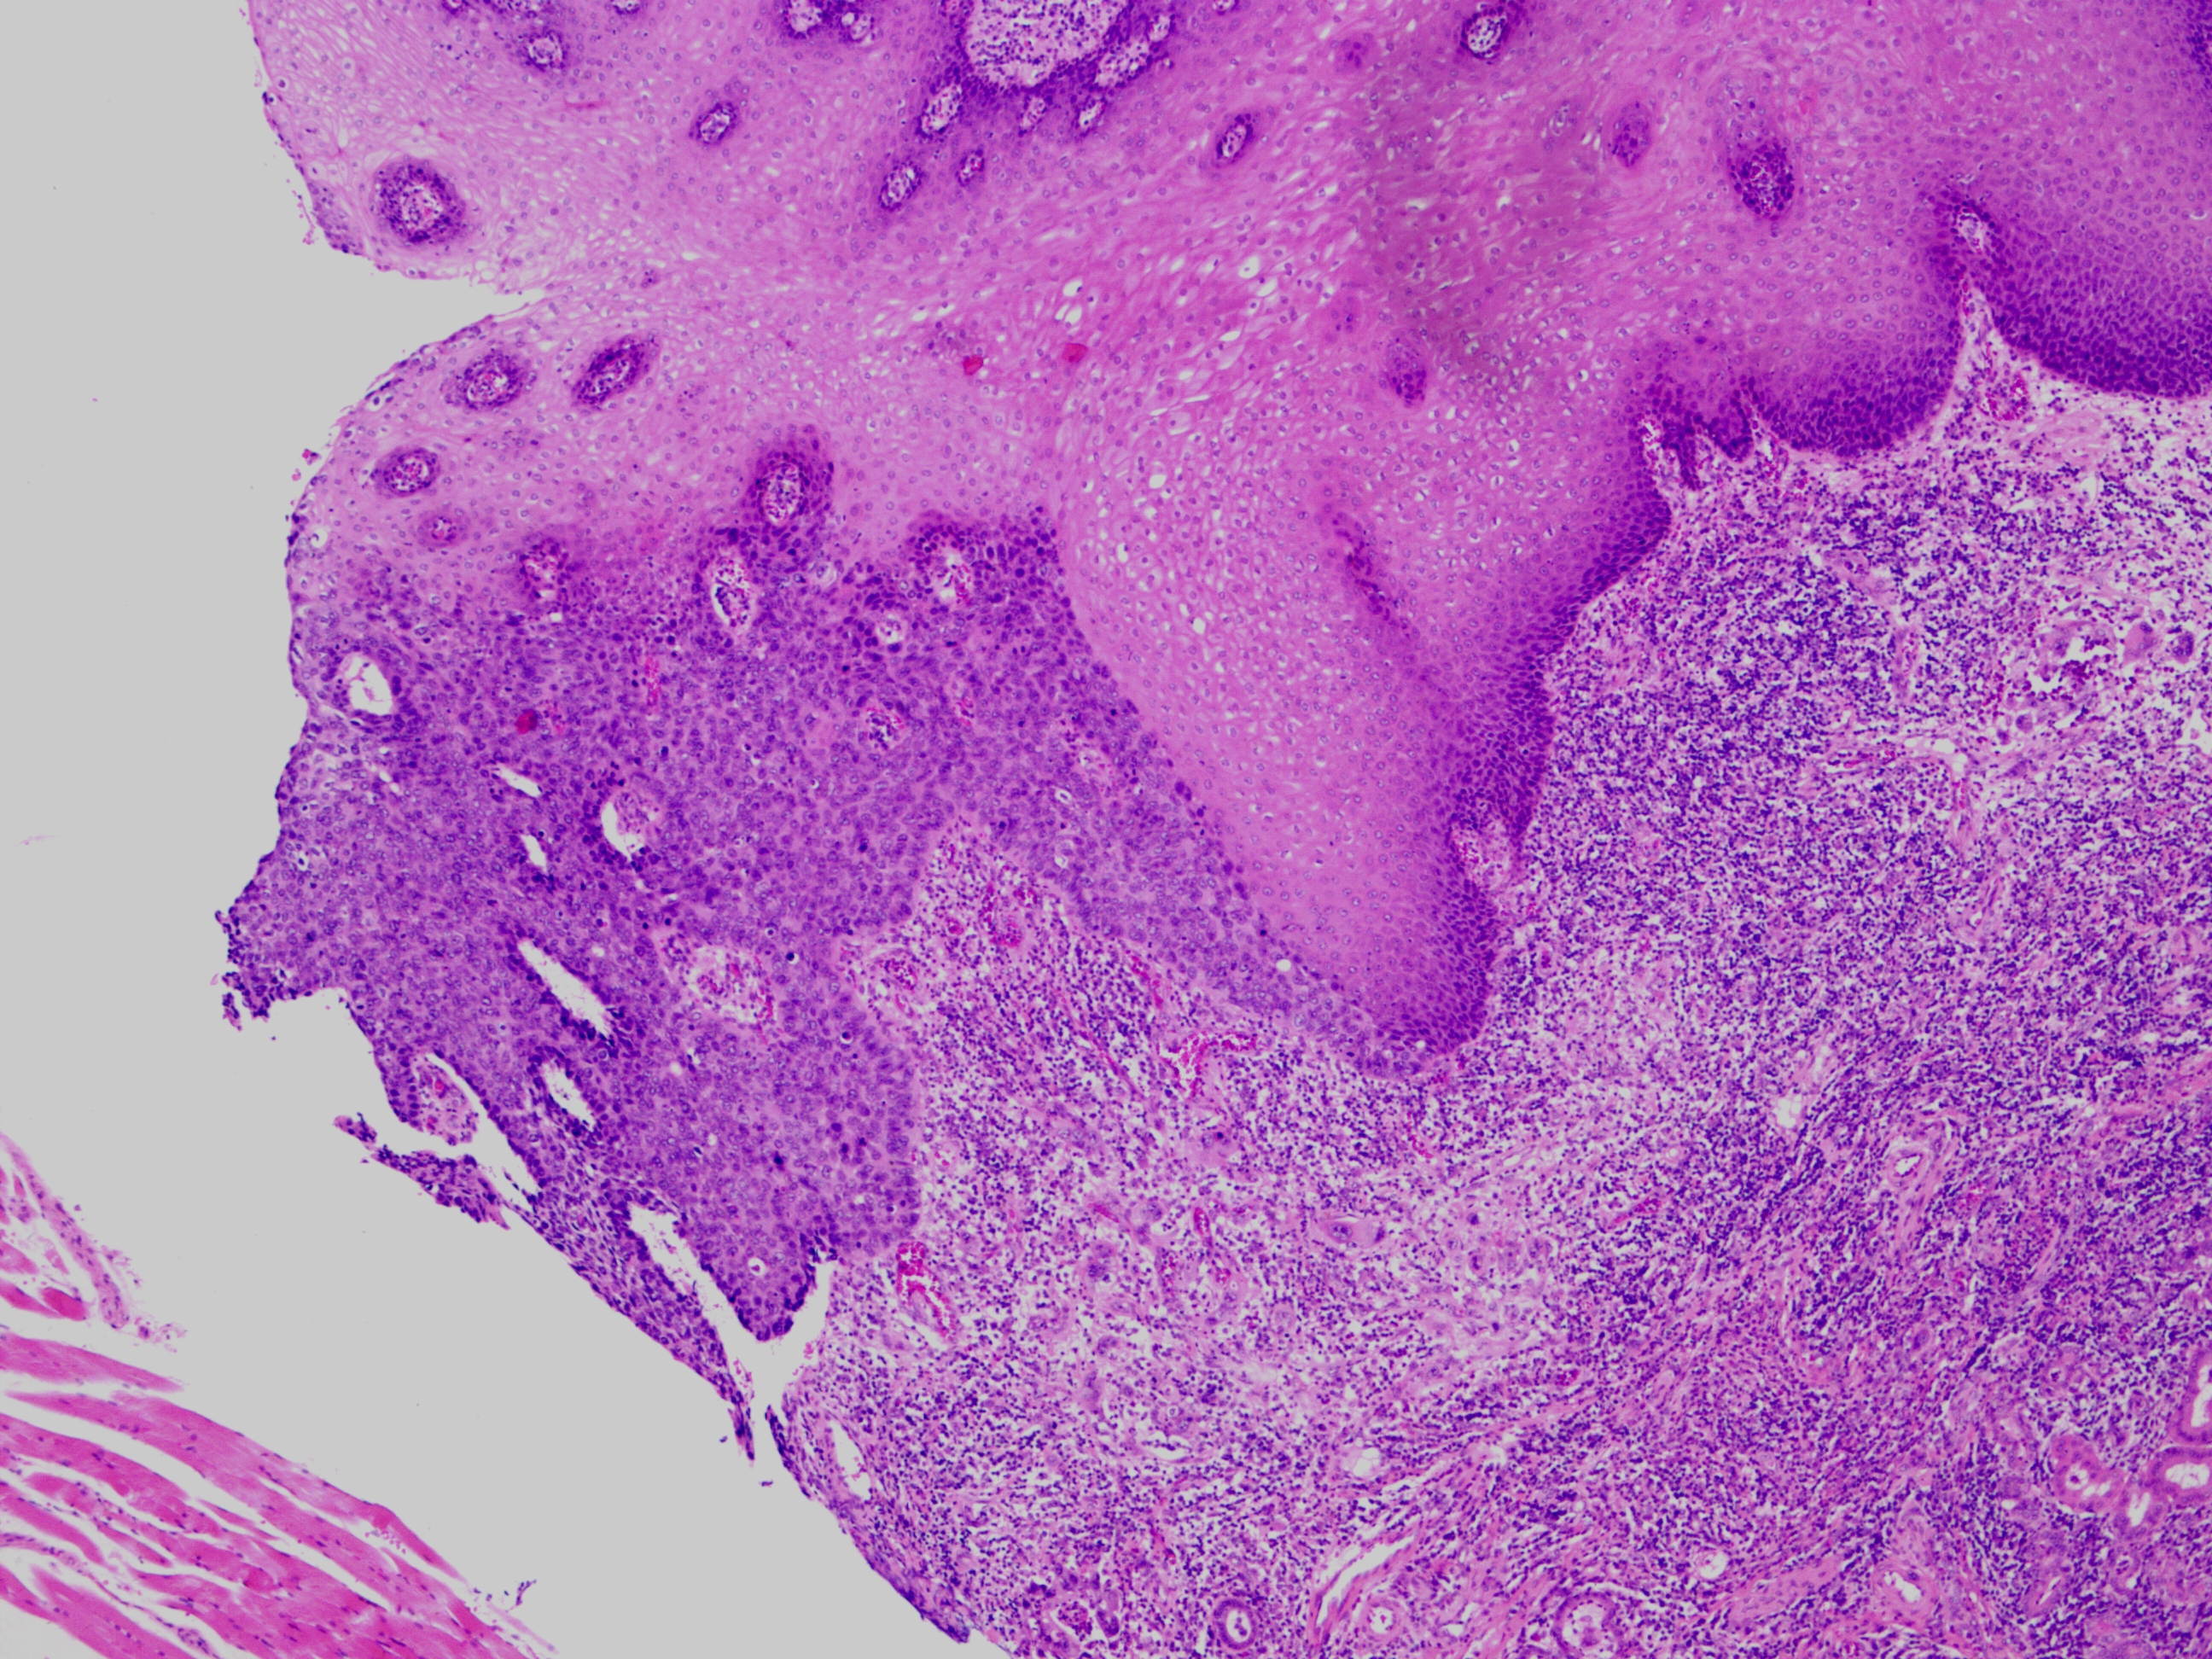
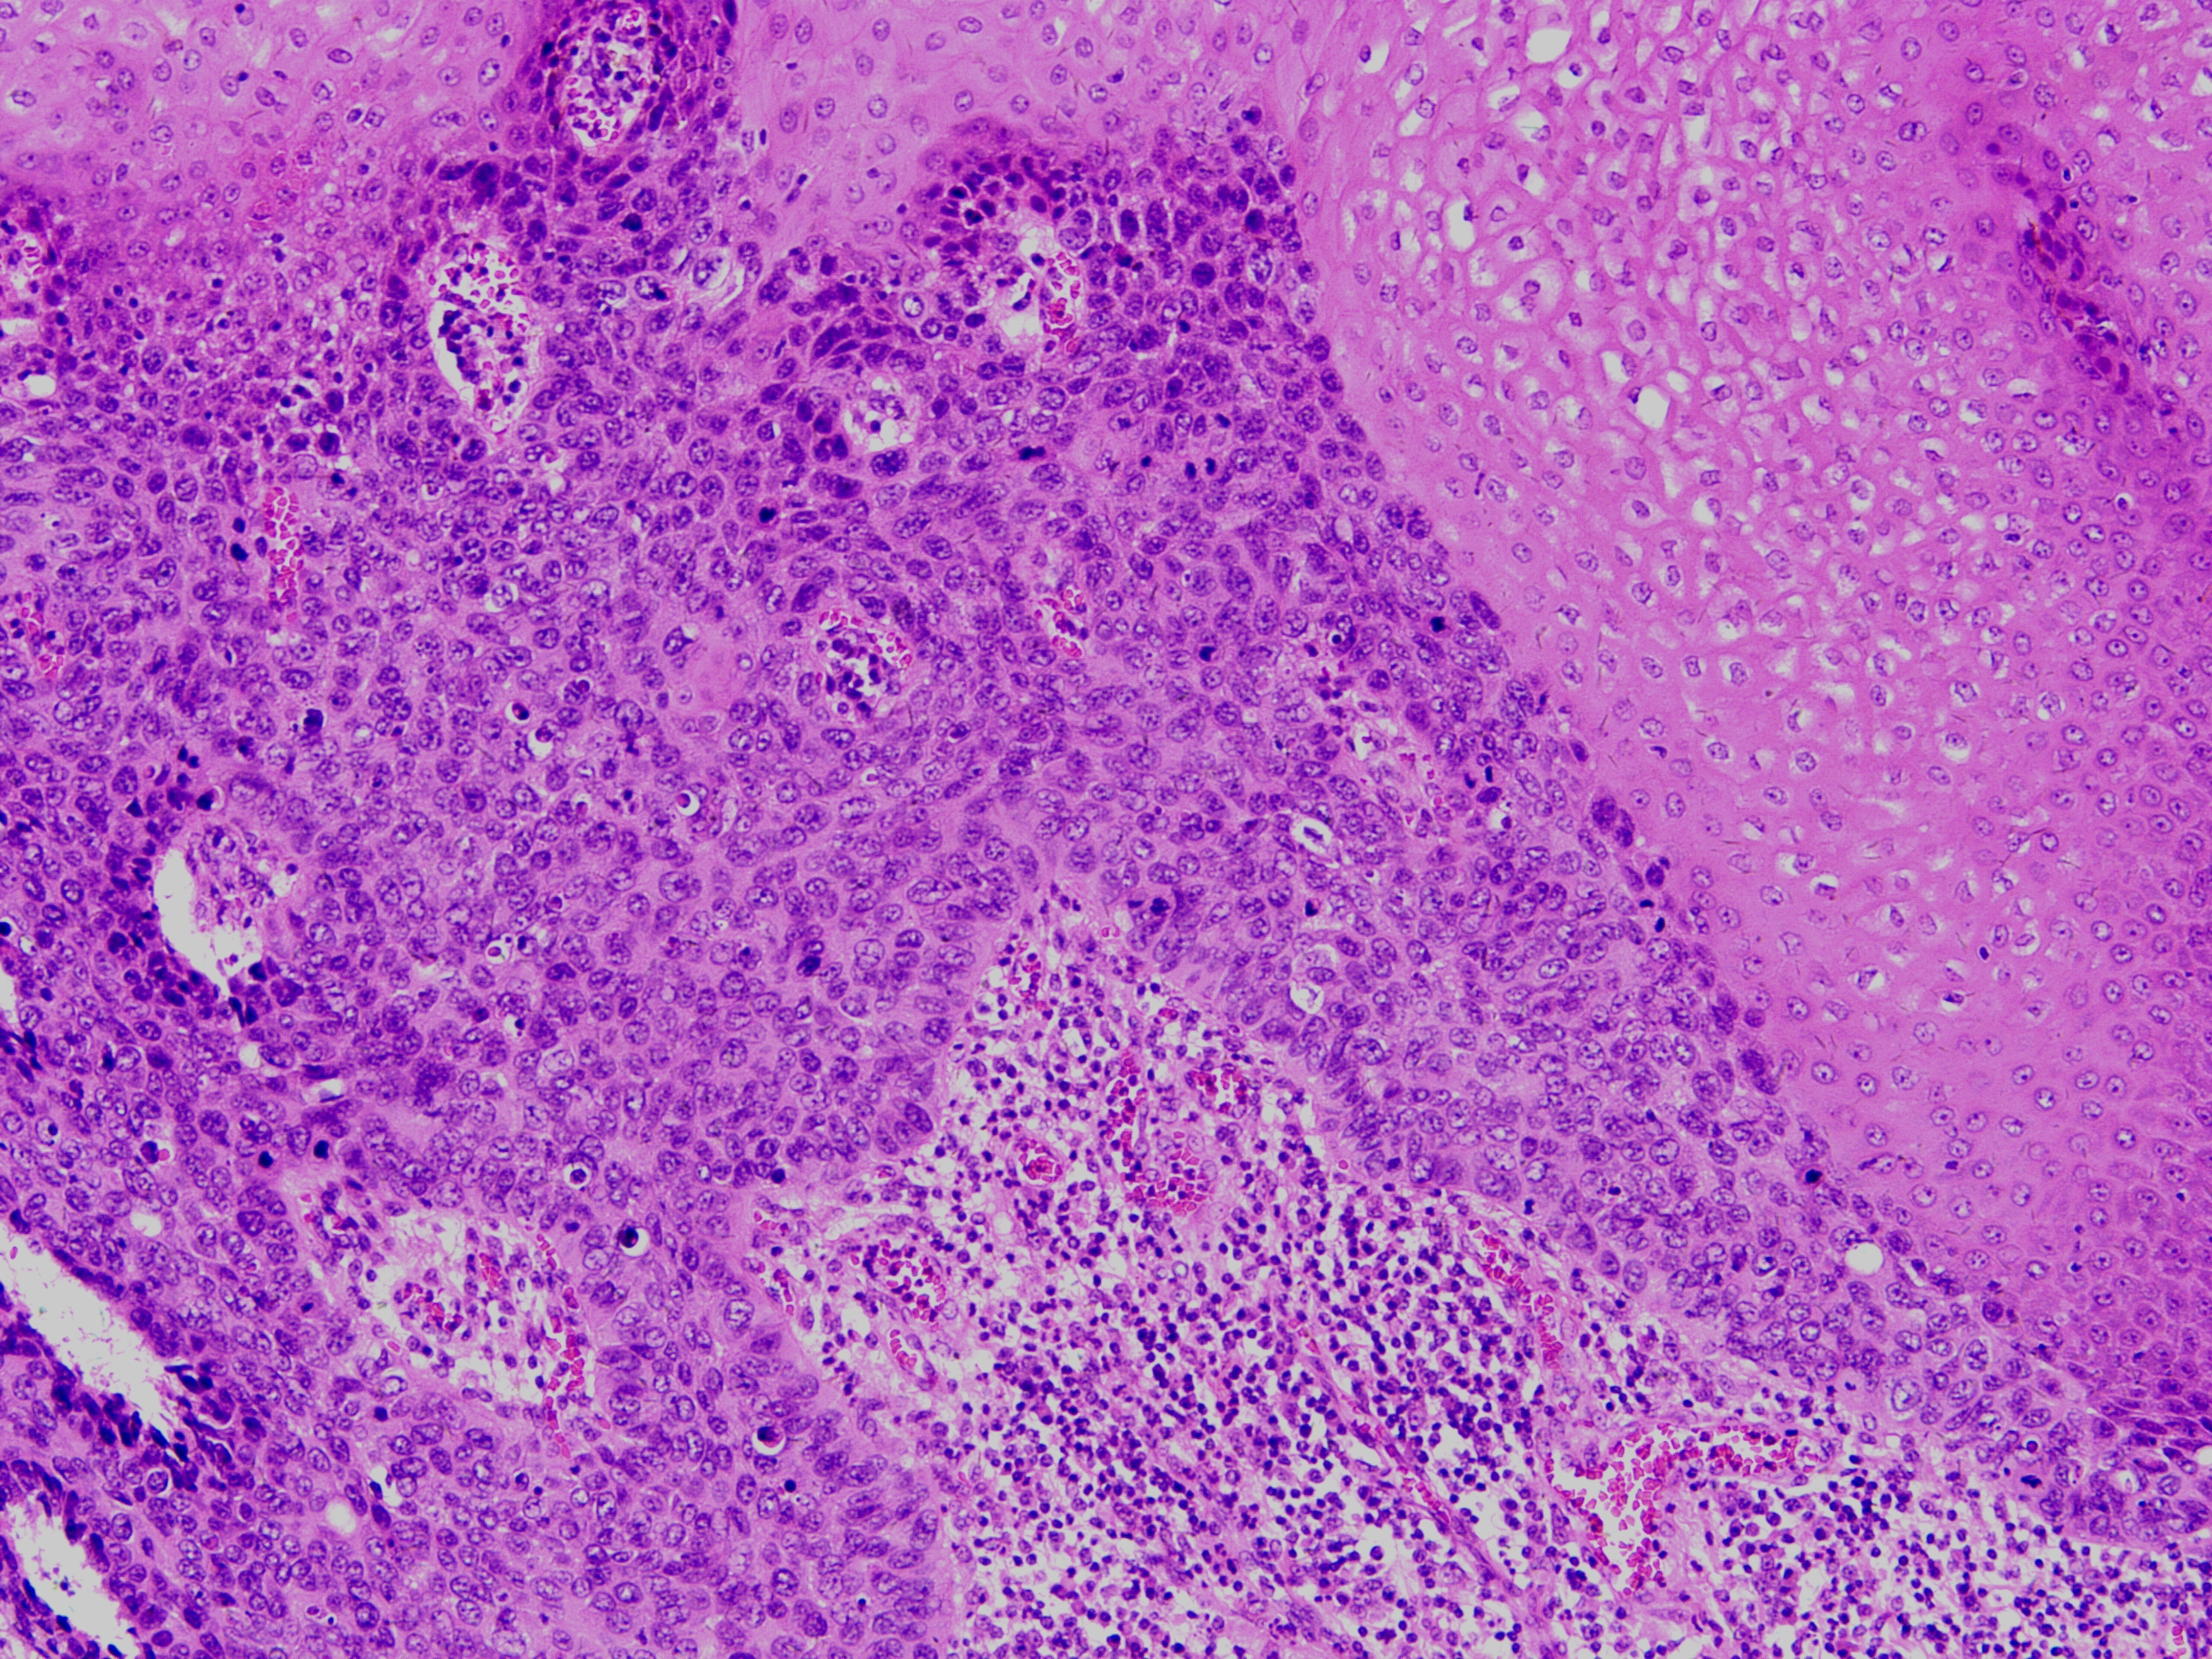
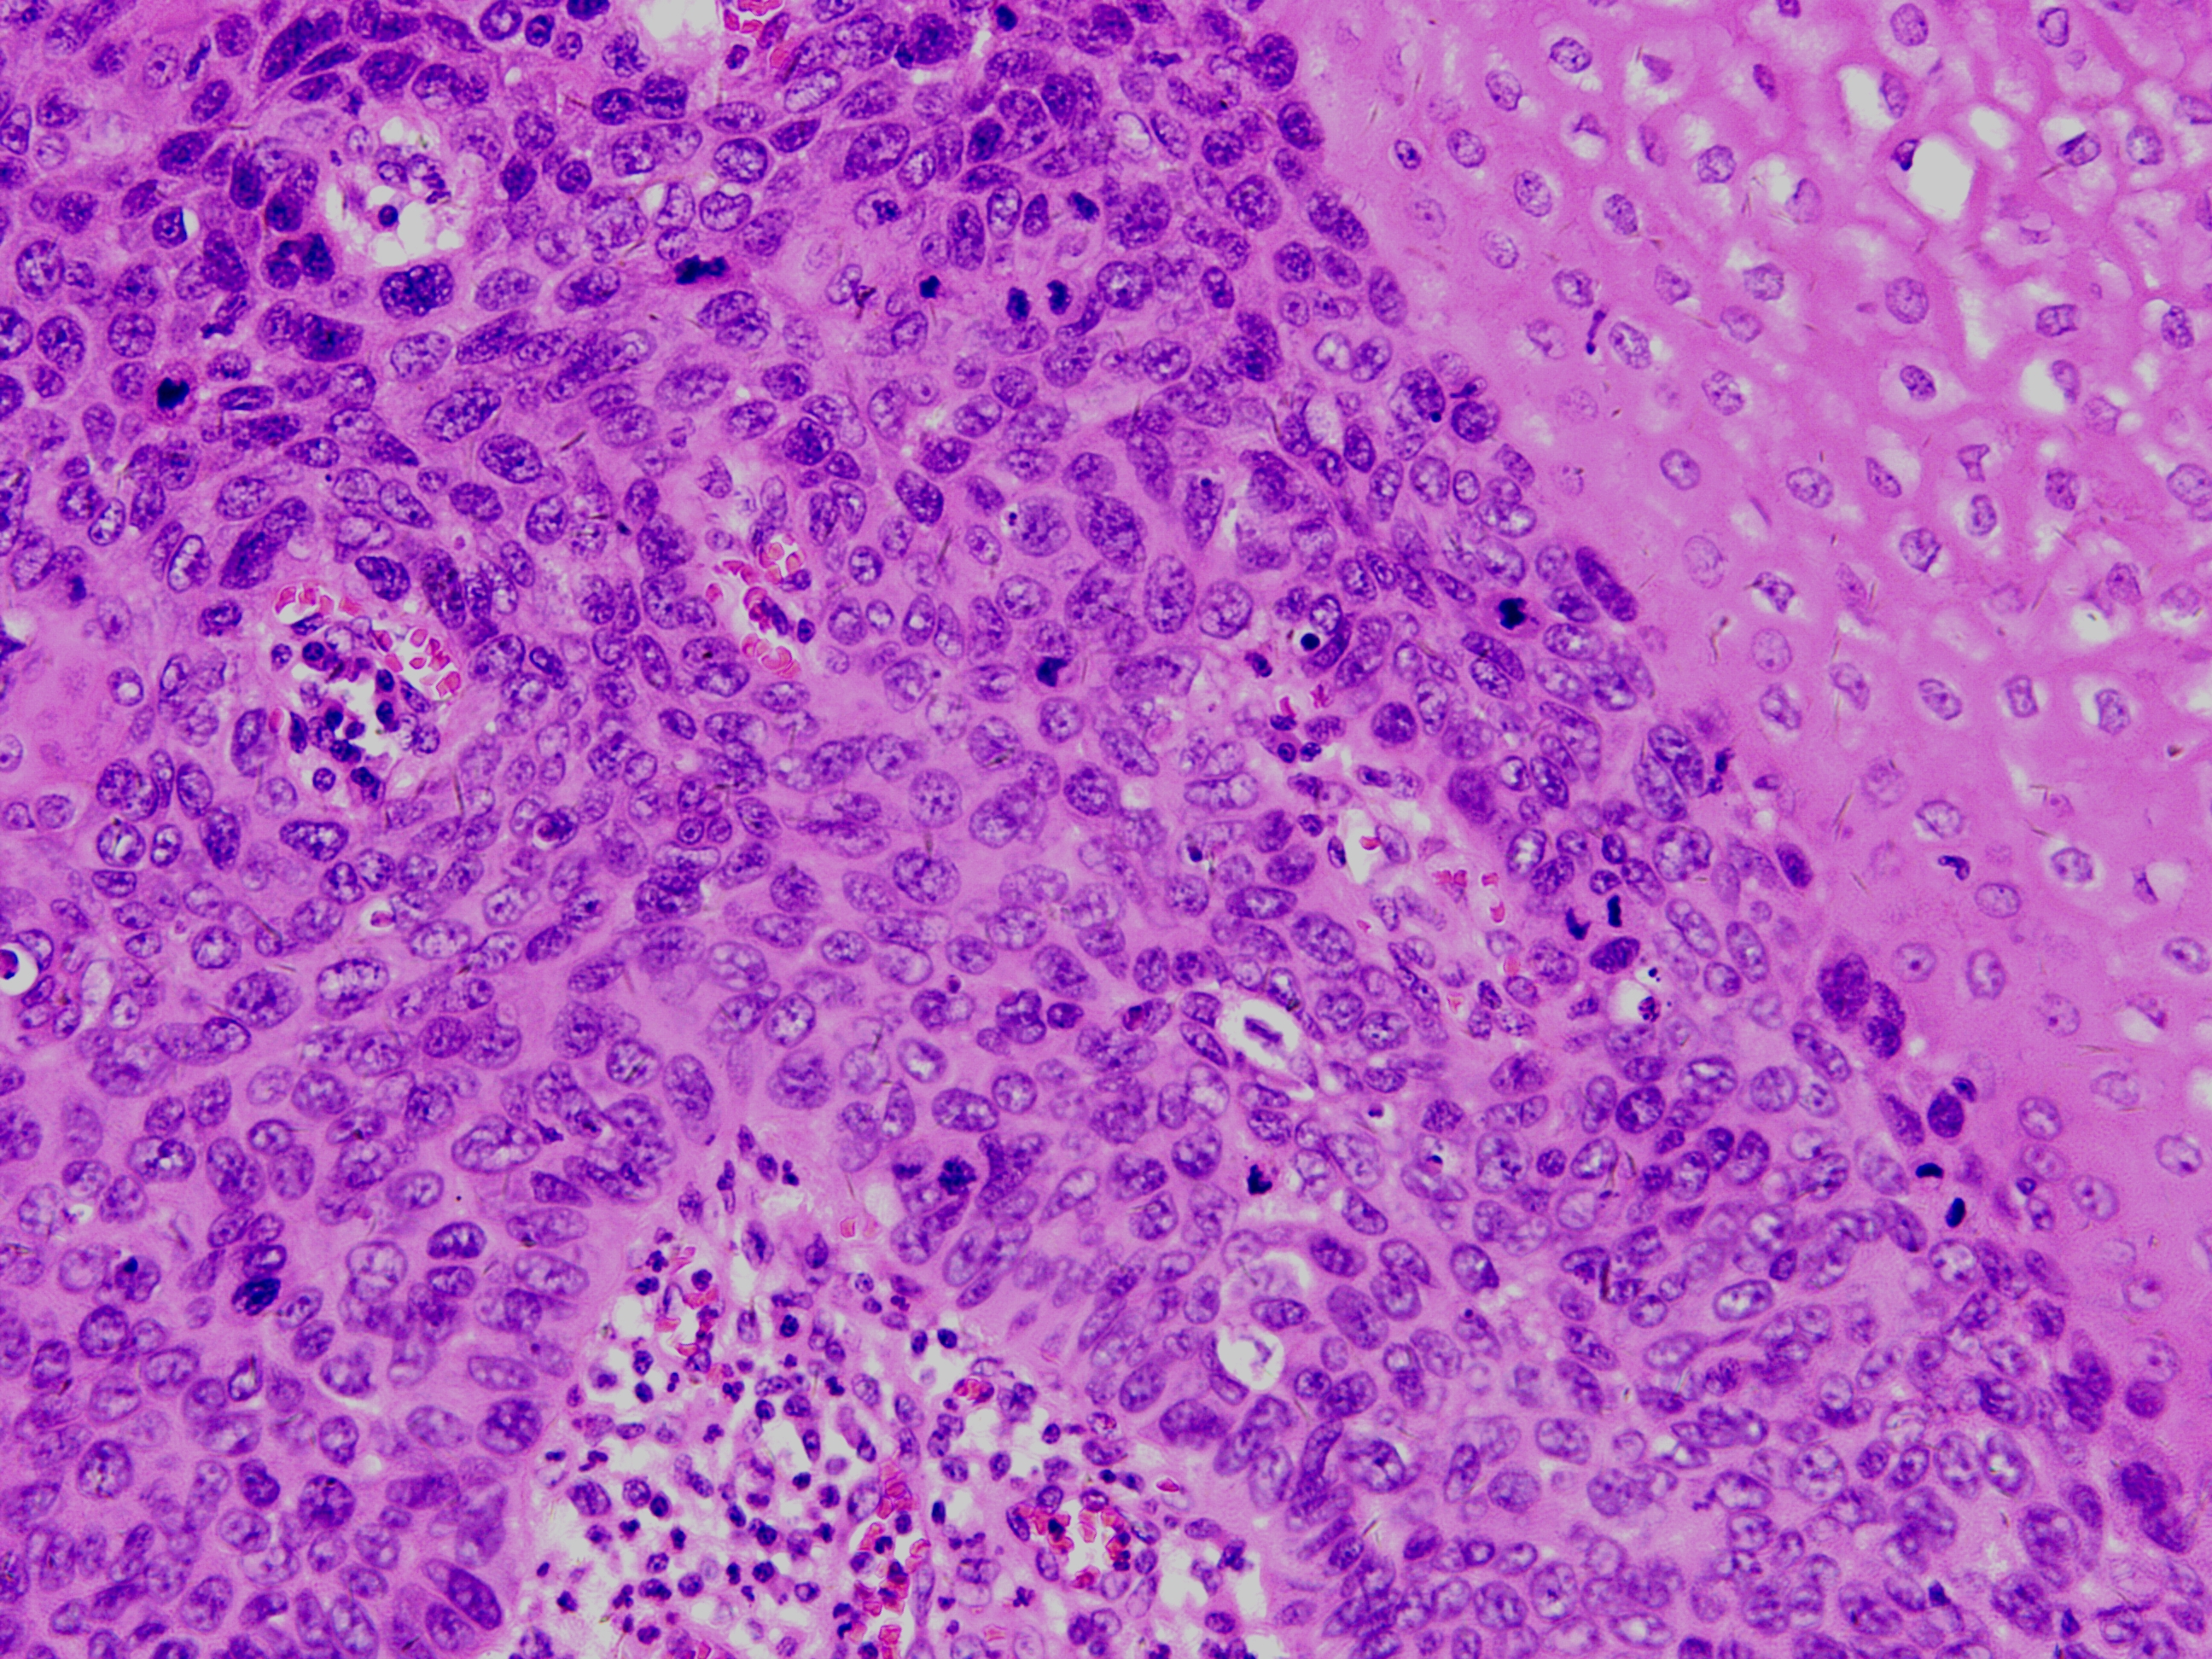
Histology of a lesion of the tongue (H&E). The pathologist photographed the tumor with objectives of 4×, 10× and 20×, in that order.
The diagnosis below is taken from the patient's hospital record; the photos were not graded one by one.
Pathology gave a diagnosis of poorly differentiated squamous cell carcinoma (G3).